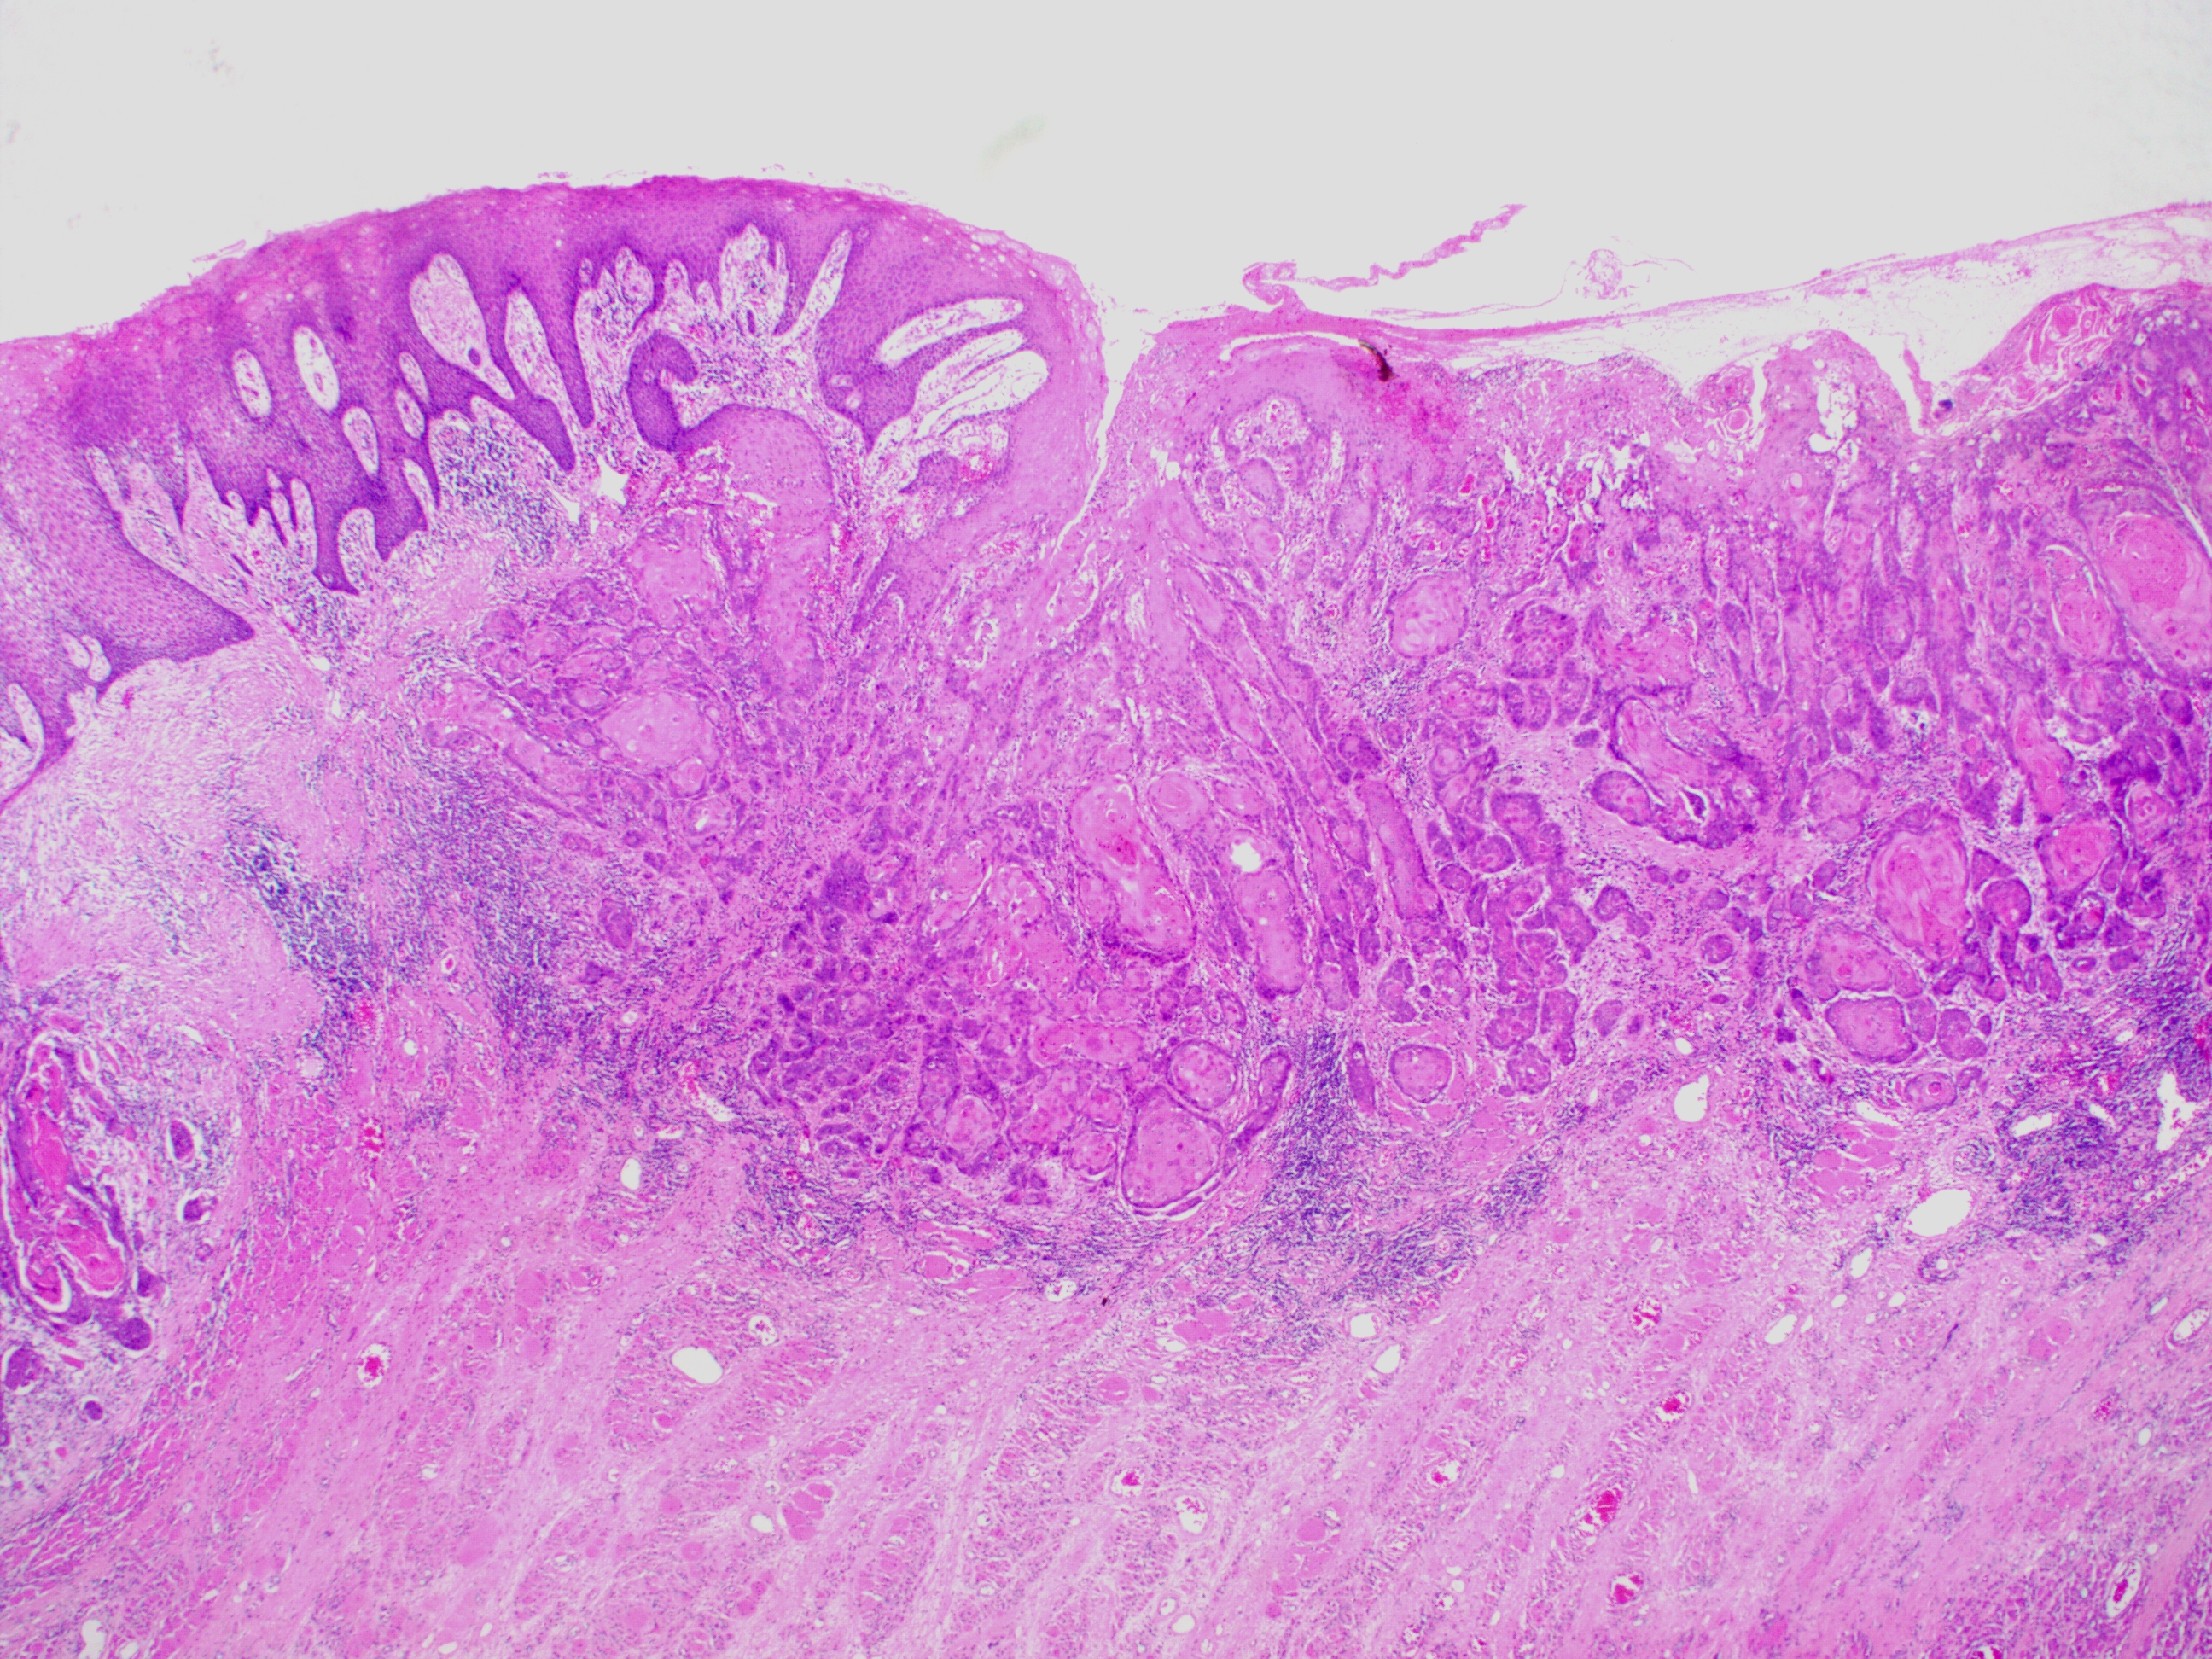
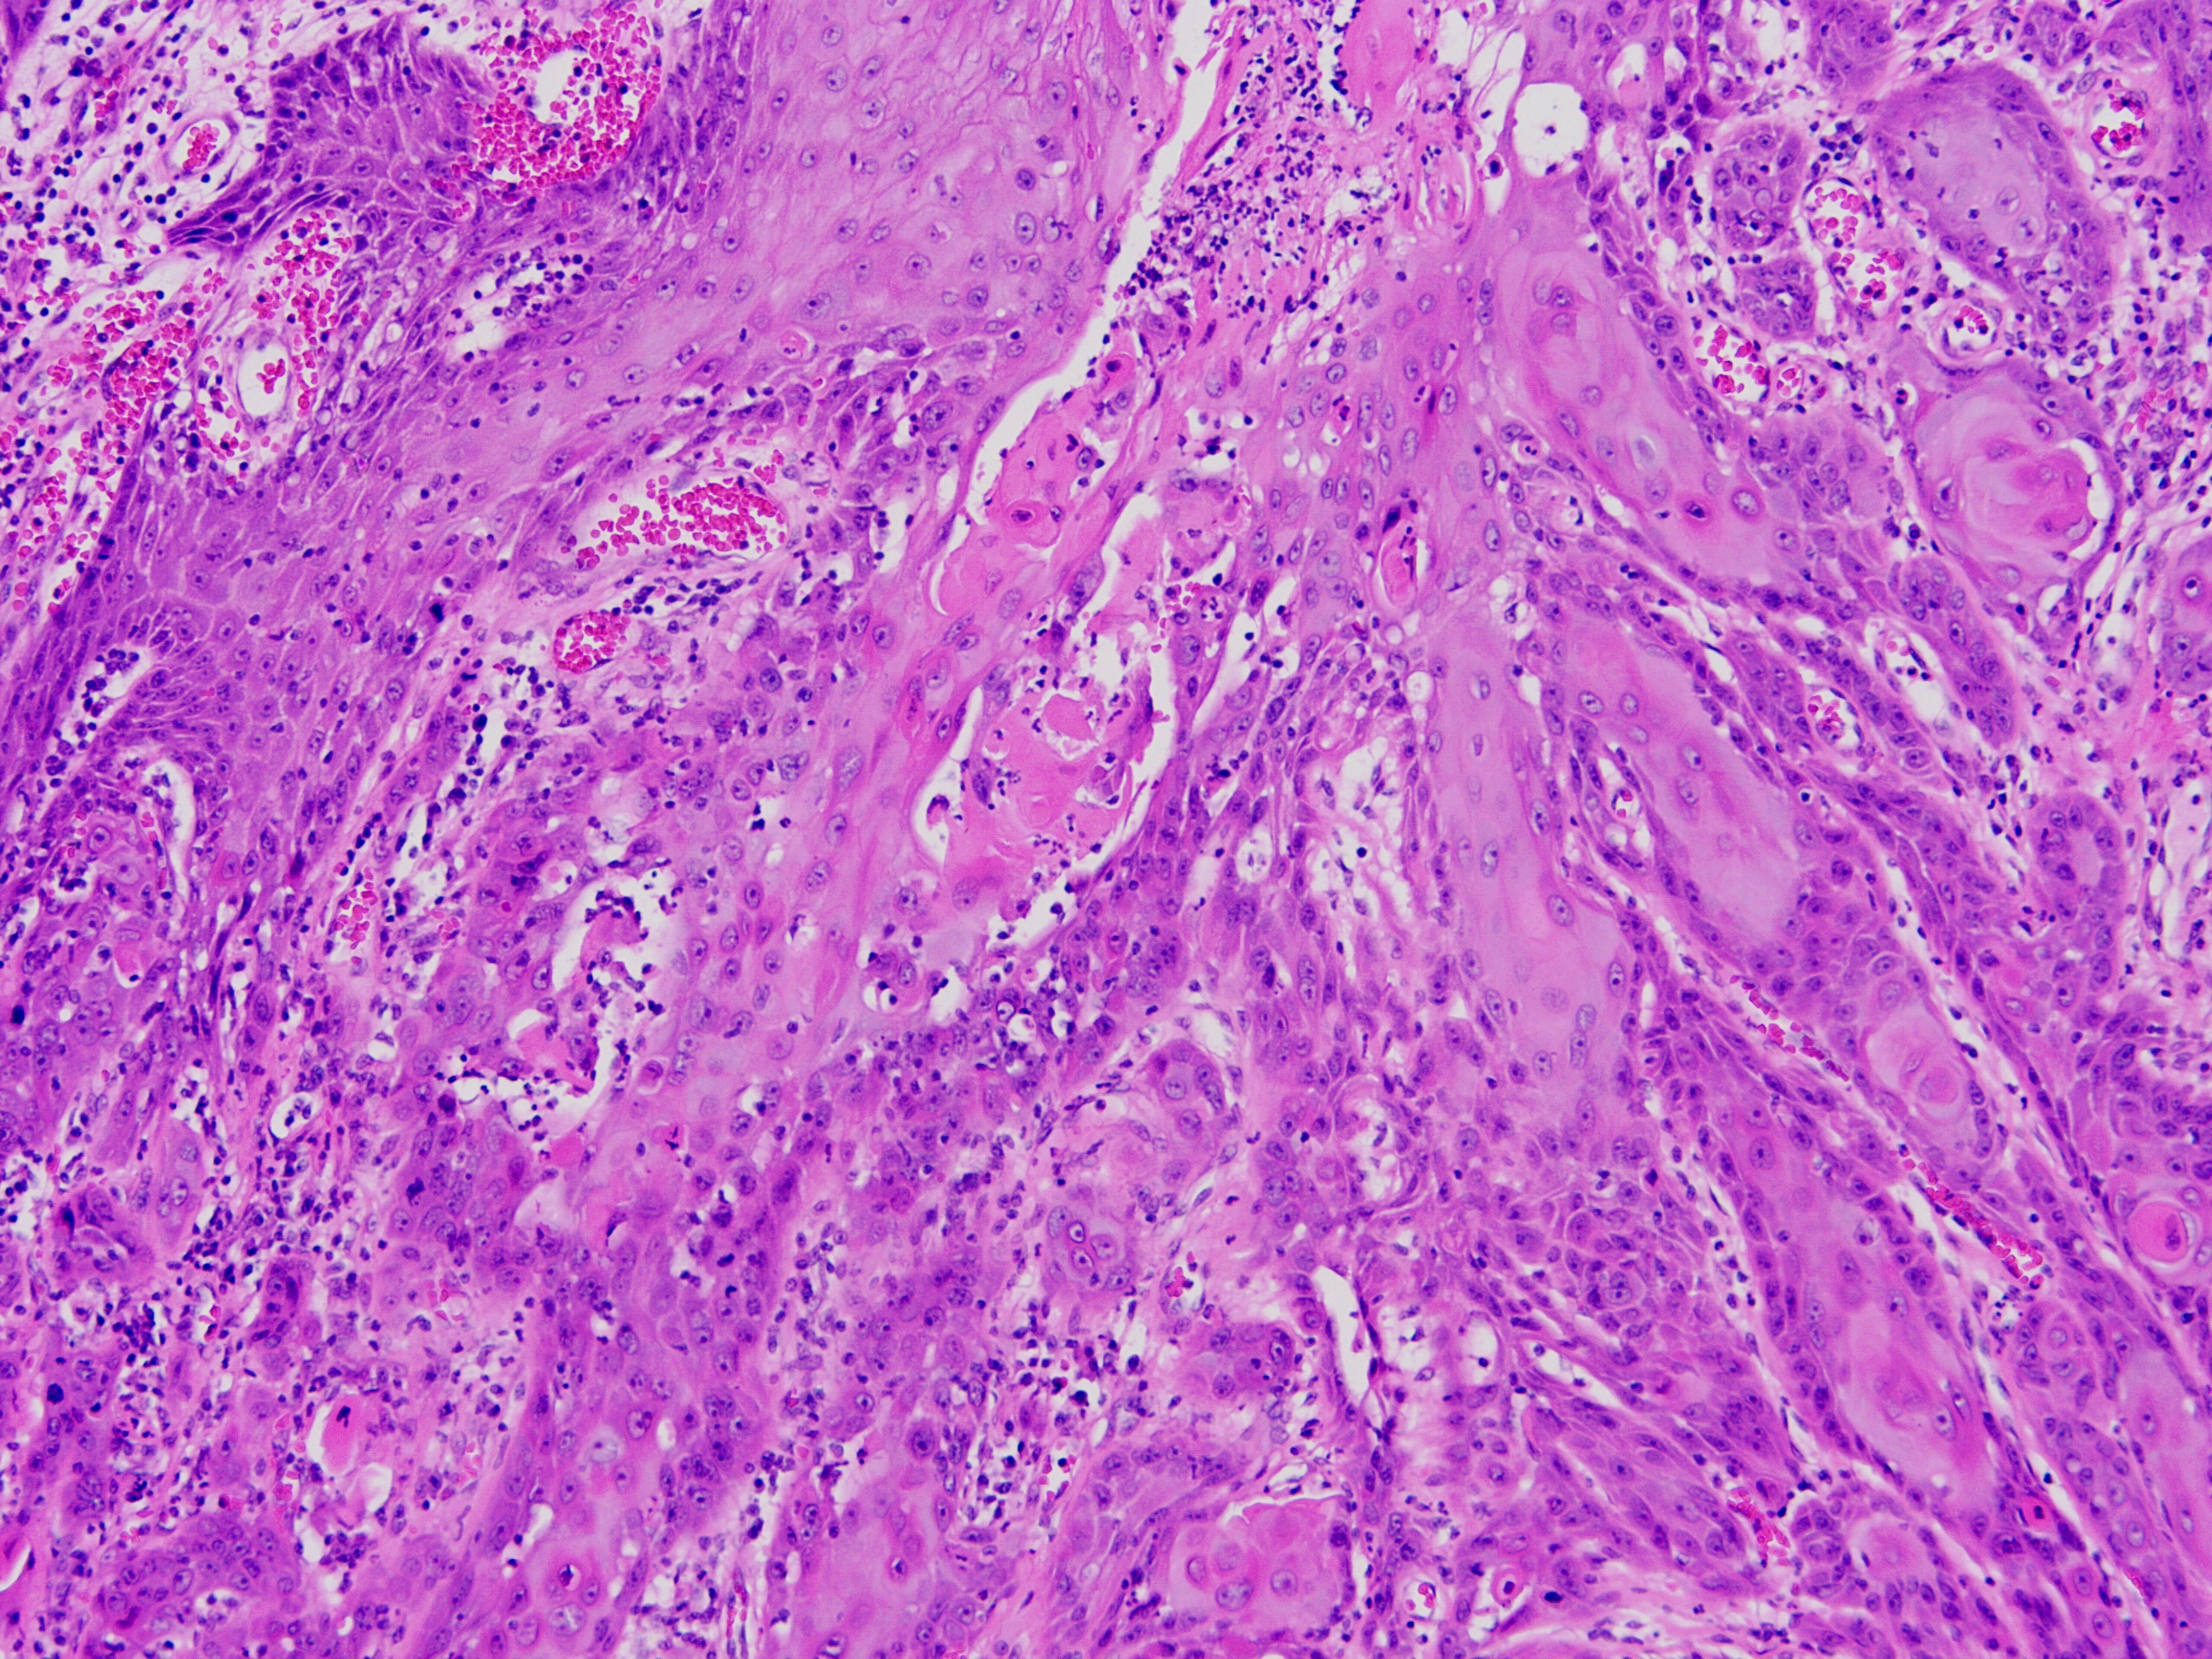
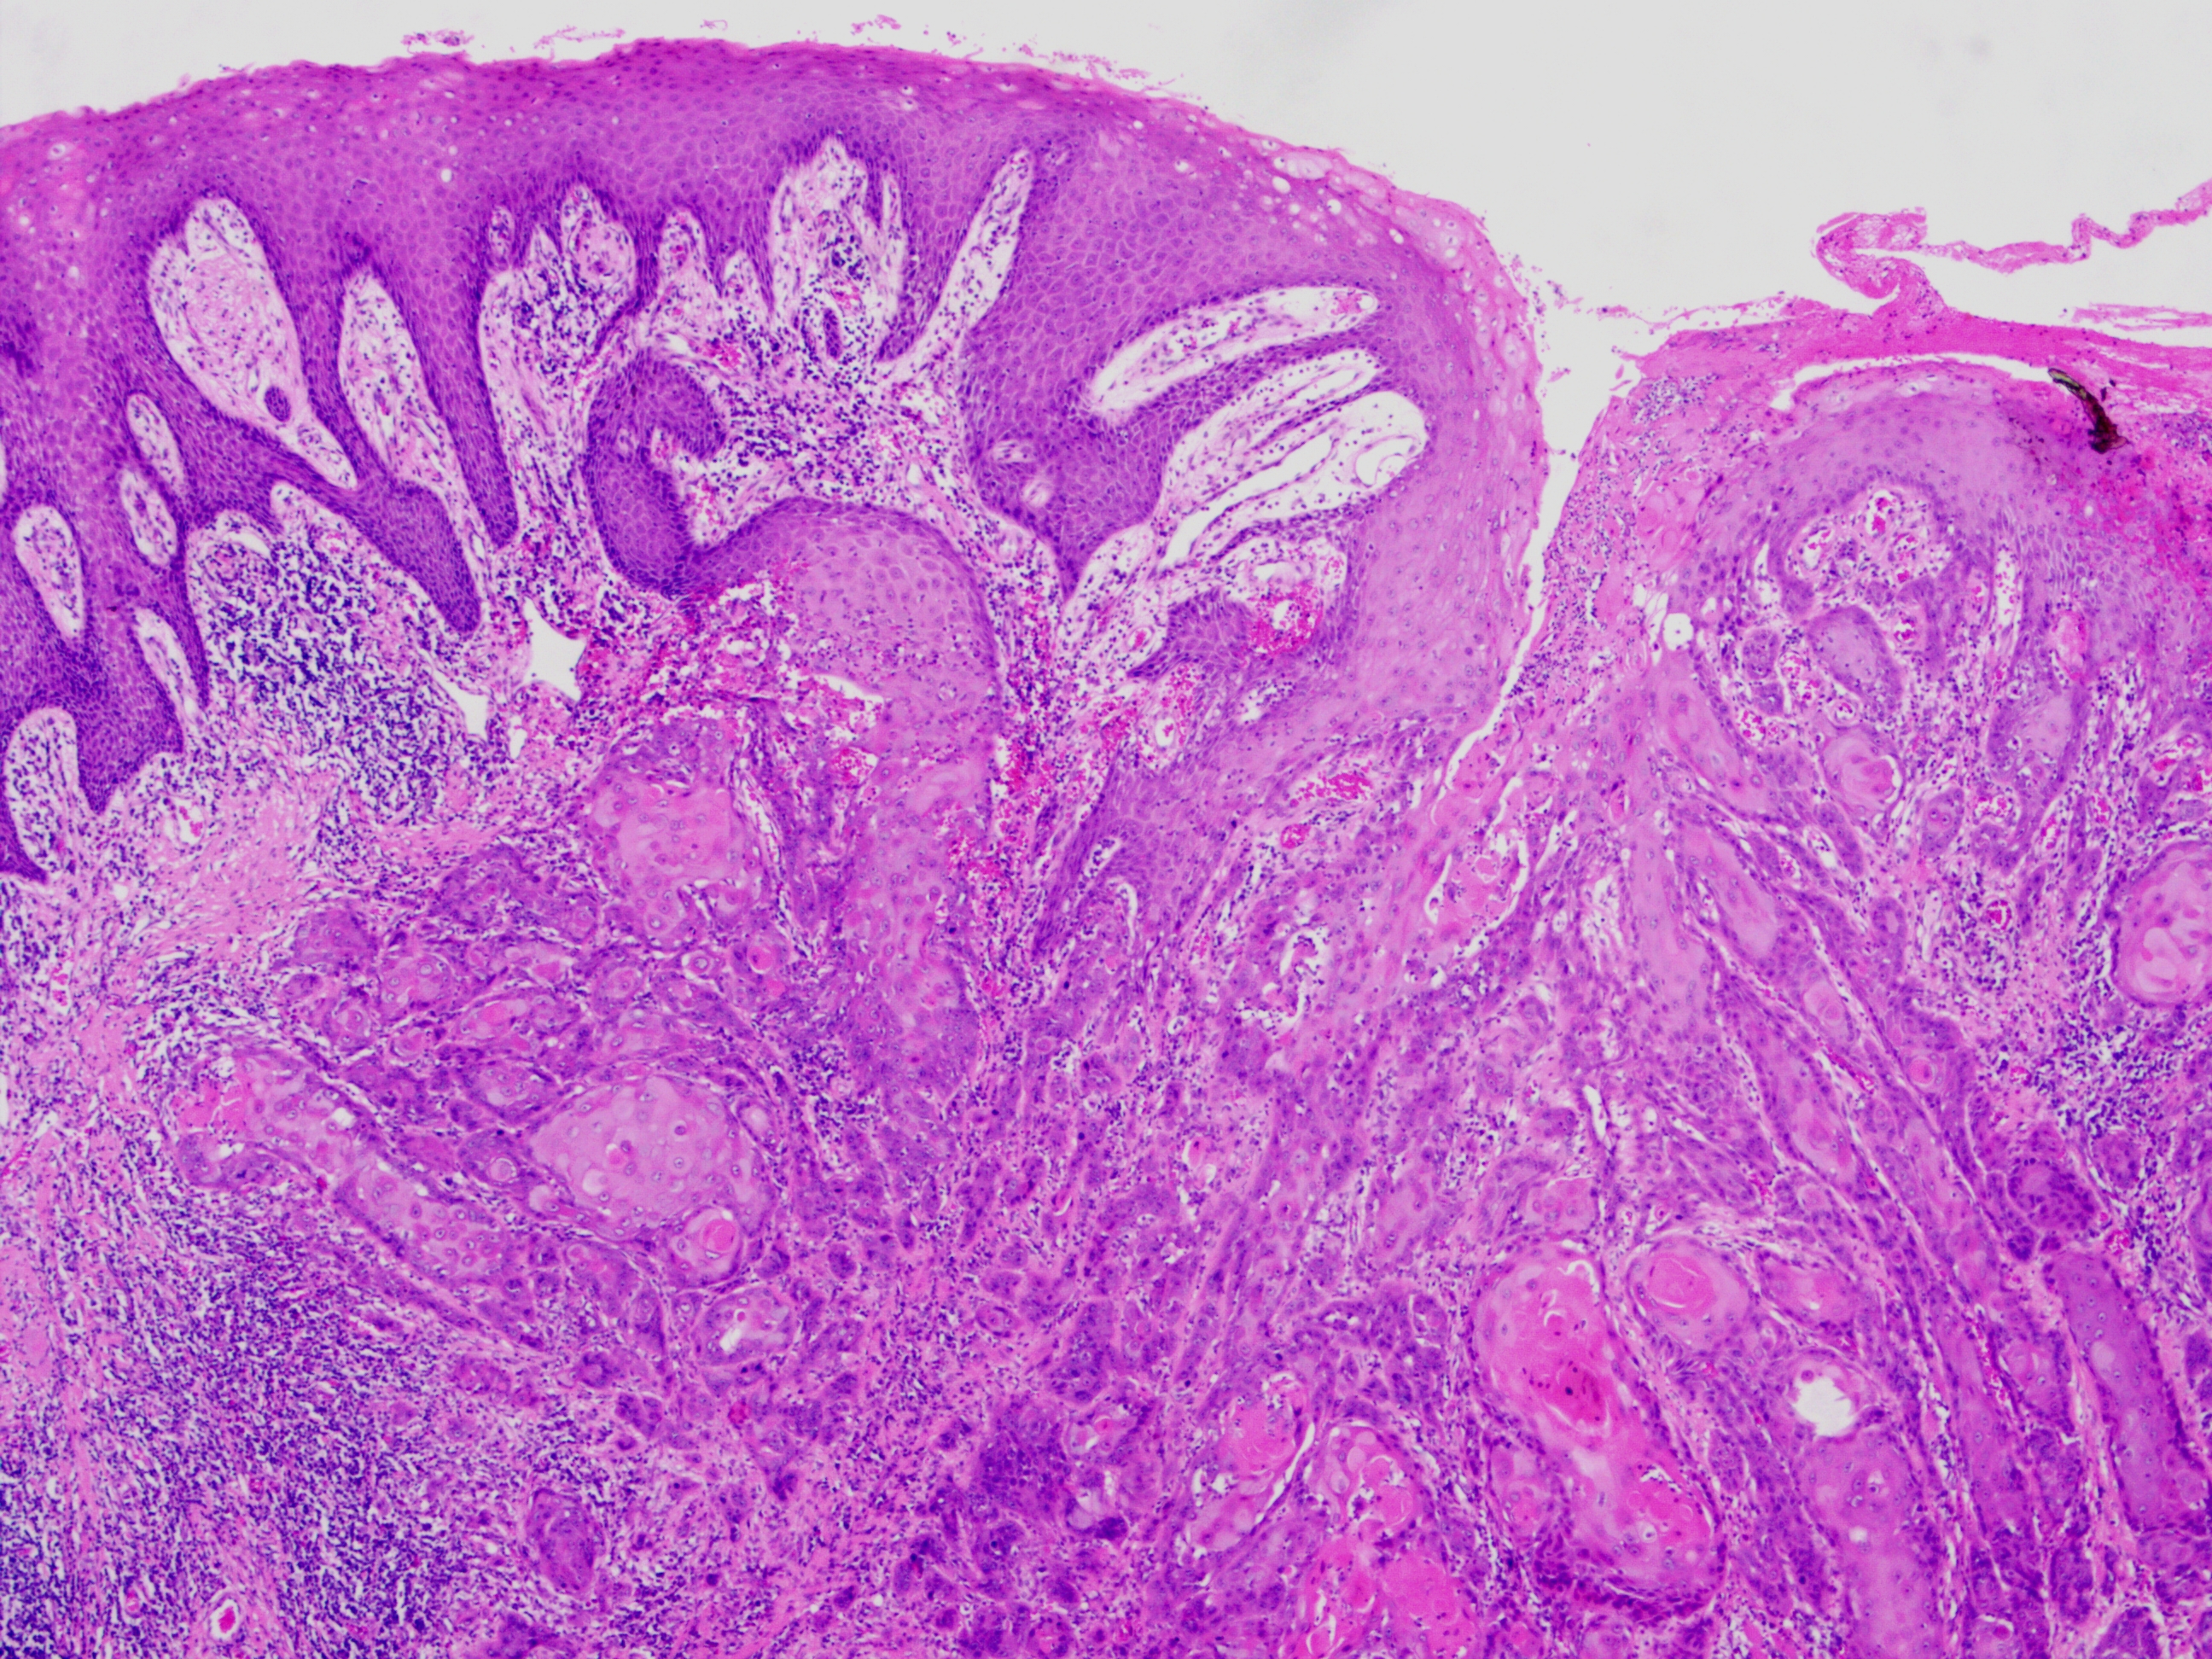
Paraffin section from the oropharynx or palate, H&E: three microscope photos from the tumor at total magnifications of 20×, 100× and 40×, in that order.
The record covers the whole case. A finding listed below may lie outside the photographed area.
The patient's tumor was reported as well differentiated squamous cell carcinoma of the oropharynx or palate. The record shows no perineural invasion (PNI), vascular invasion or regional lymph node metastasis. The surgical margin was clear of tumor.